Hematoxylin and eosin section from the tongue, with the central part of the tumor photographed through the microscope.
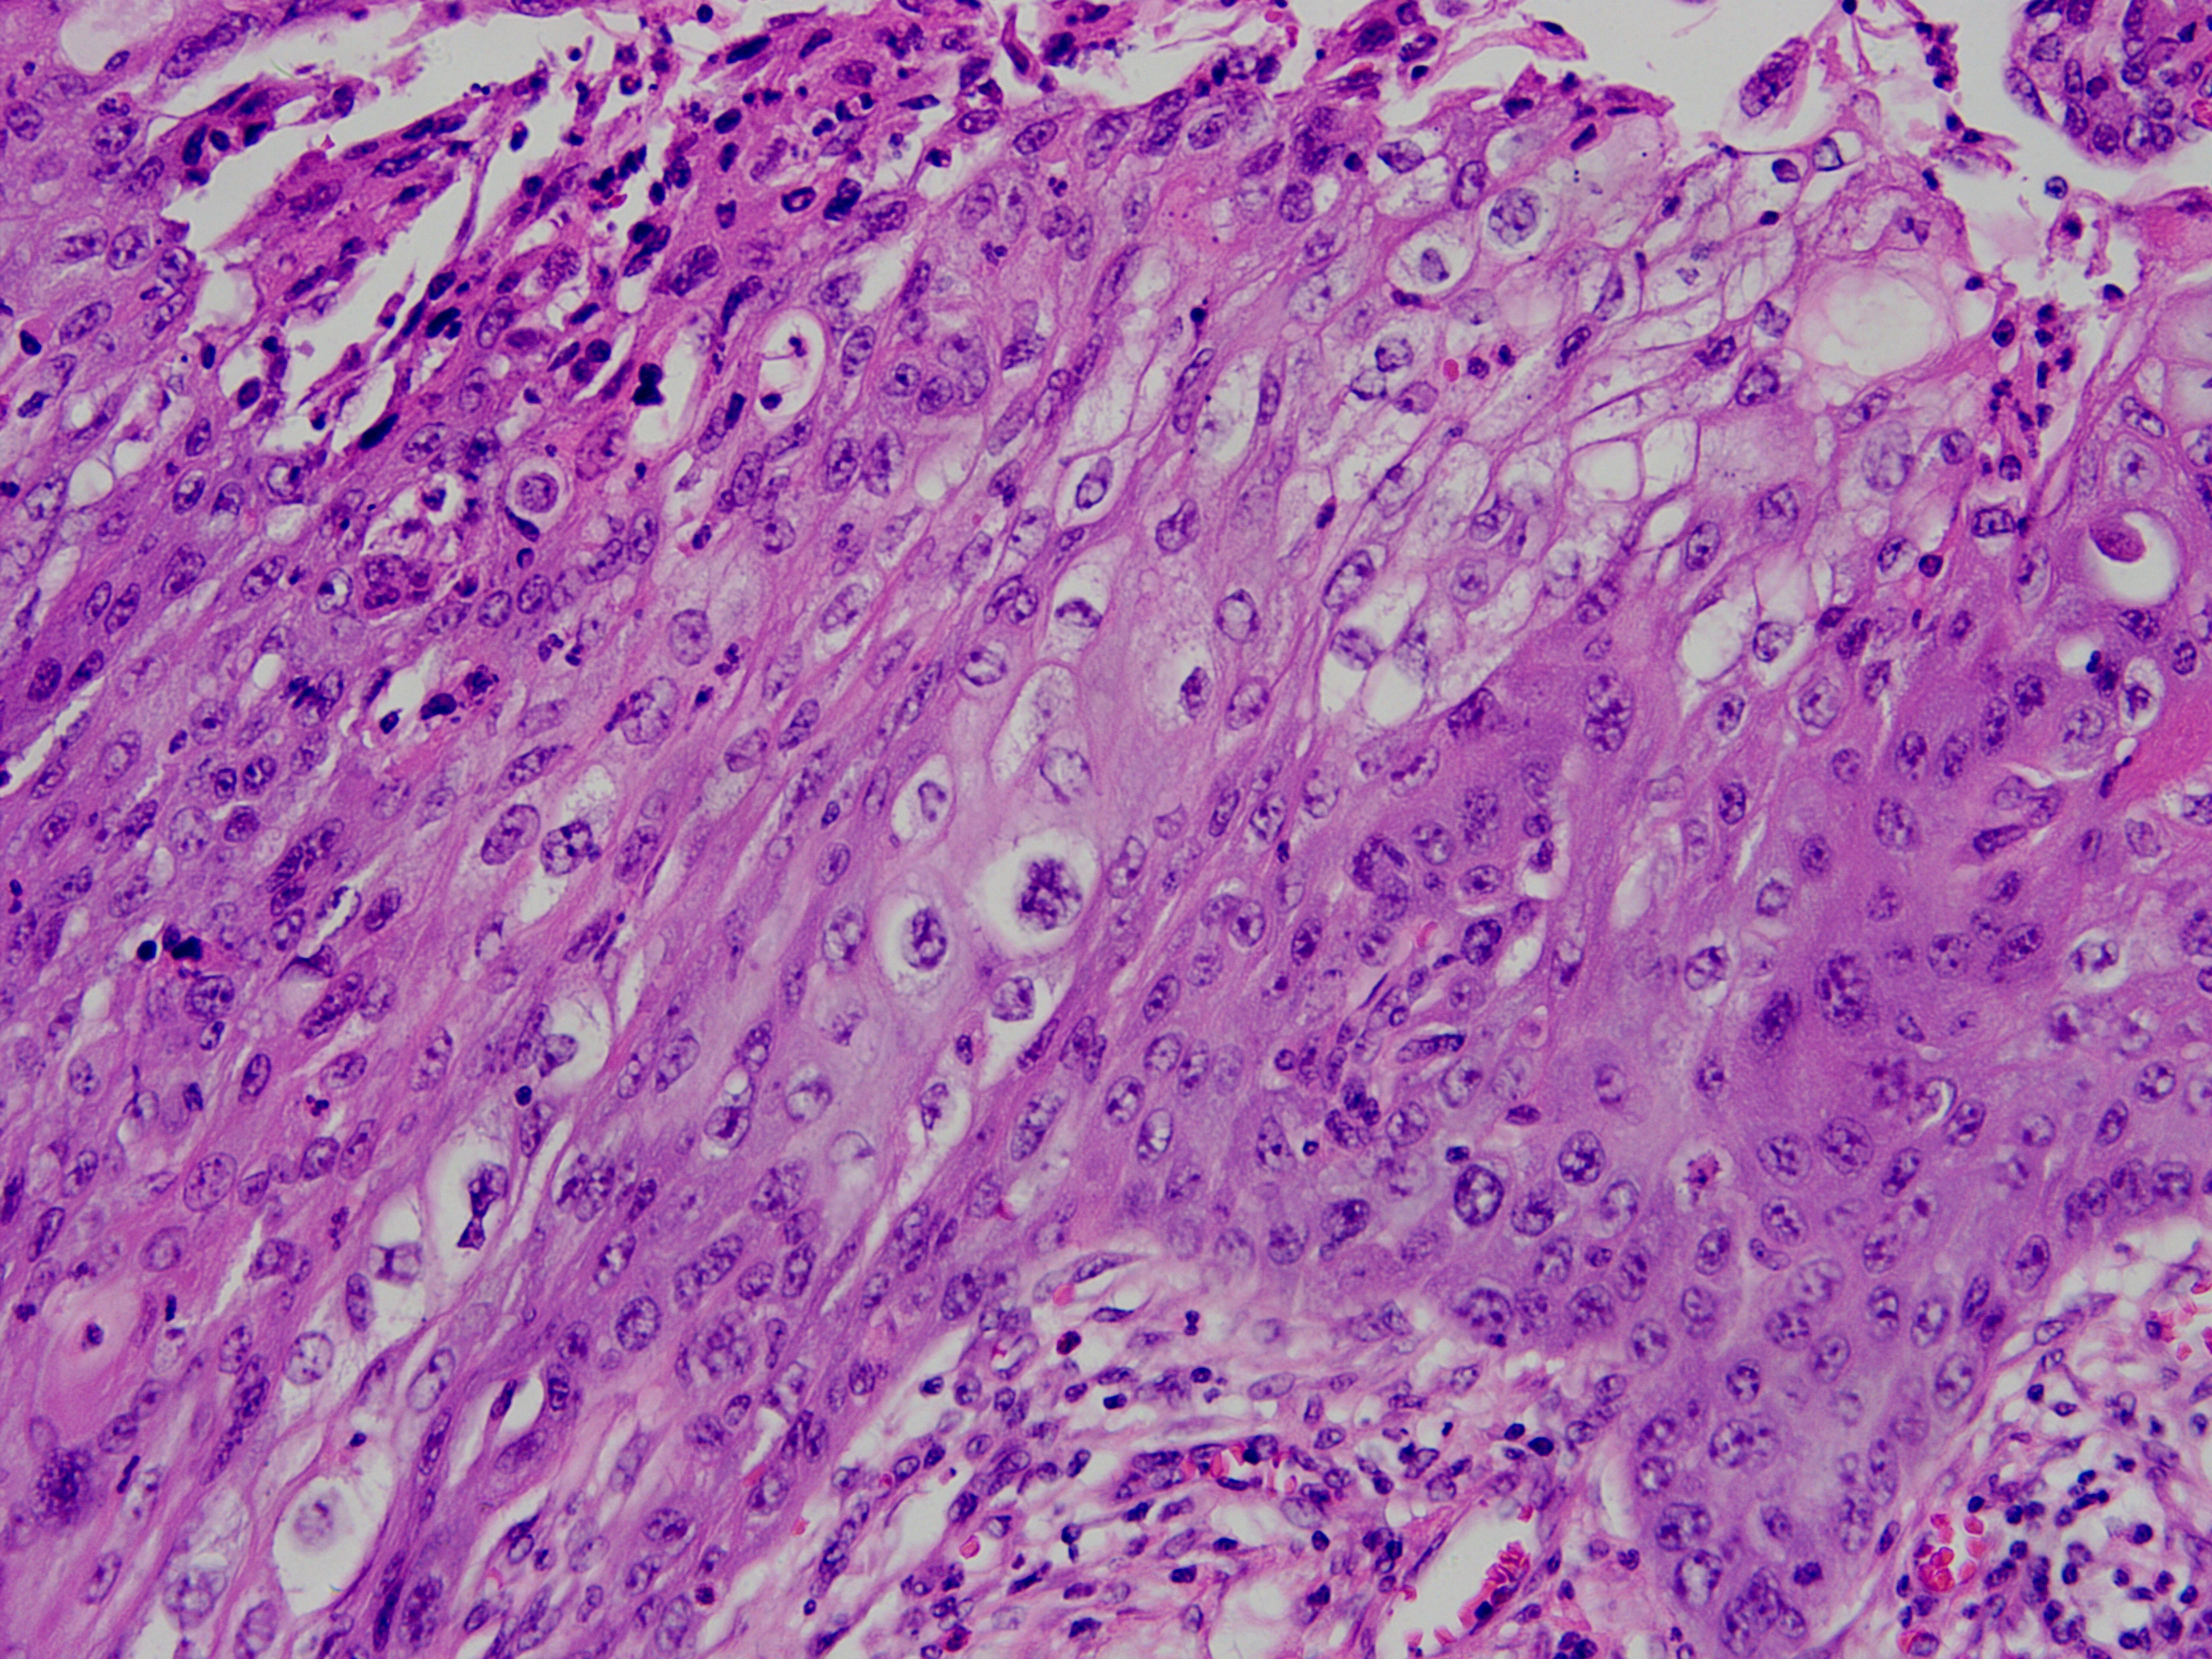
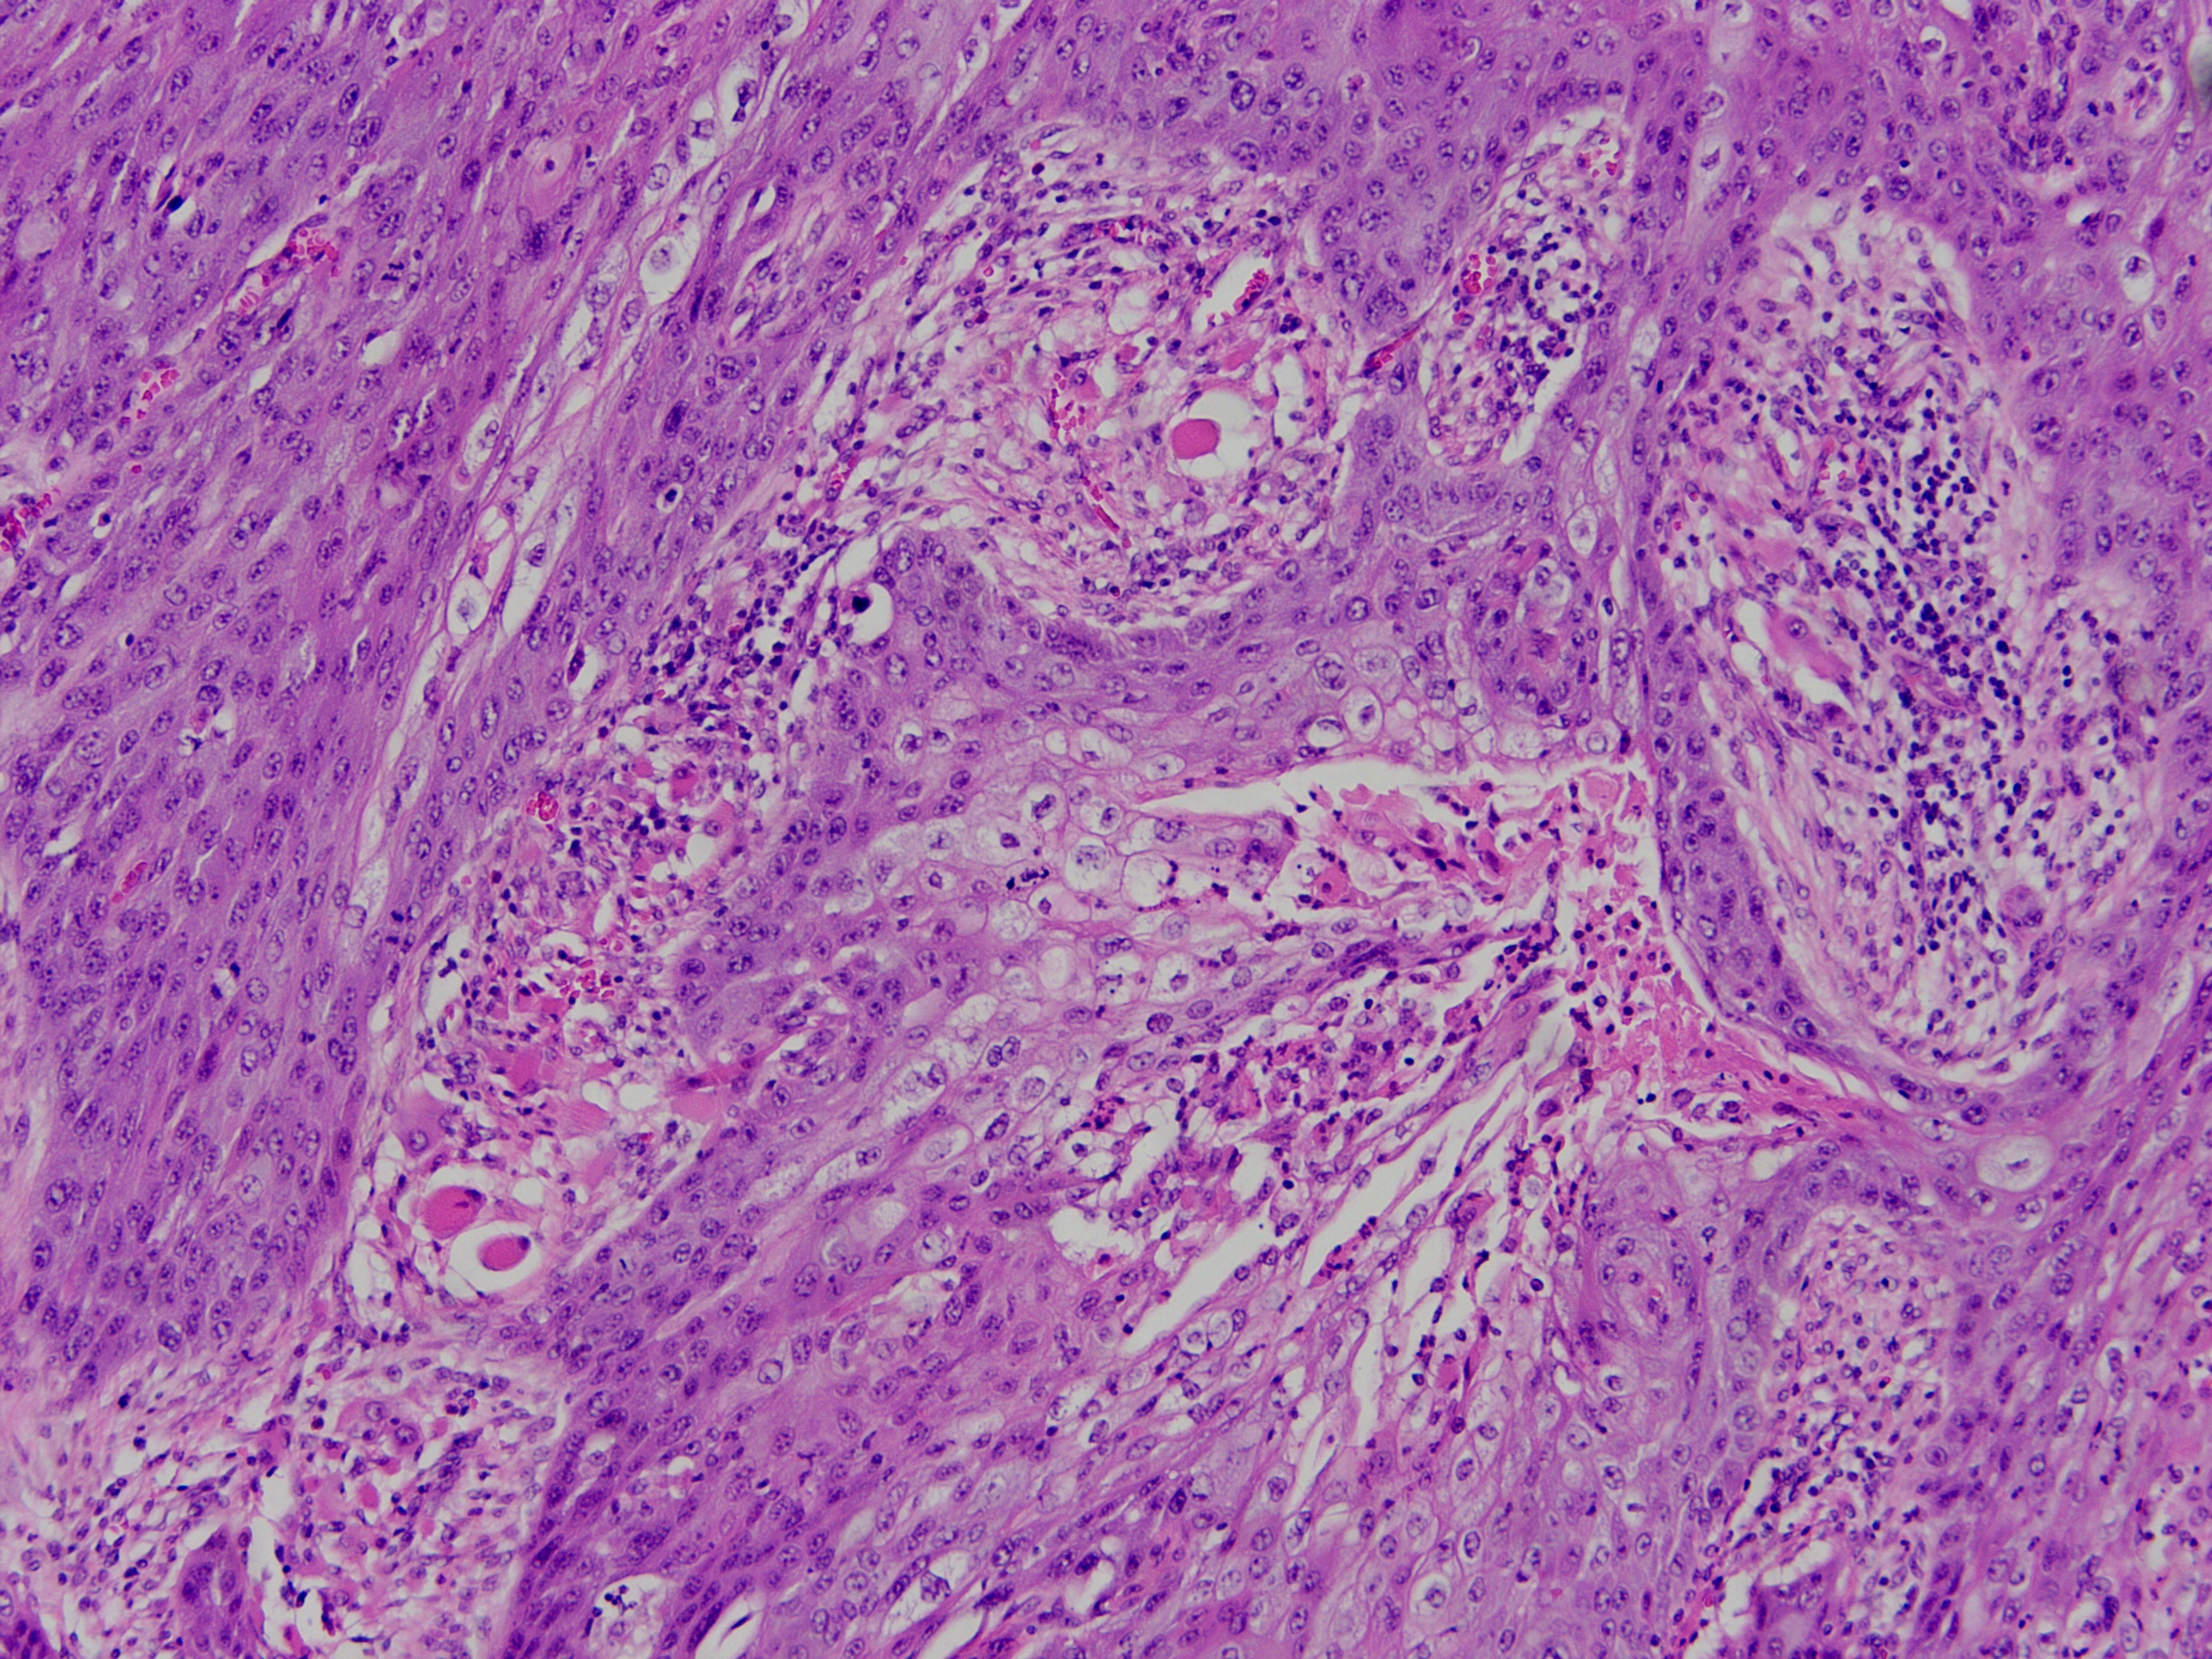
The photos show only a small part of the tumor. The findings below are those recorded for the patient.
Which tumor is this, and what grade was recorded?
Moderately differentiated squamous cell carcinoma (G2).
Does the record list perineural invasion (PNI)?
No, none was recorded.
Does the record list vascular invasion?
No, none was recorded.
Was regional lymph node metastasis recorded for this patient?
No, none was recorded.
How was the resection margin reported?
Clear of tumor.